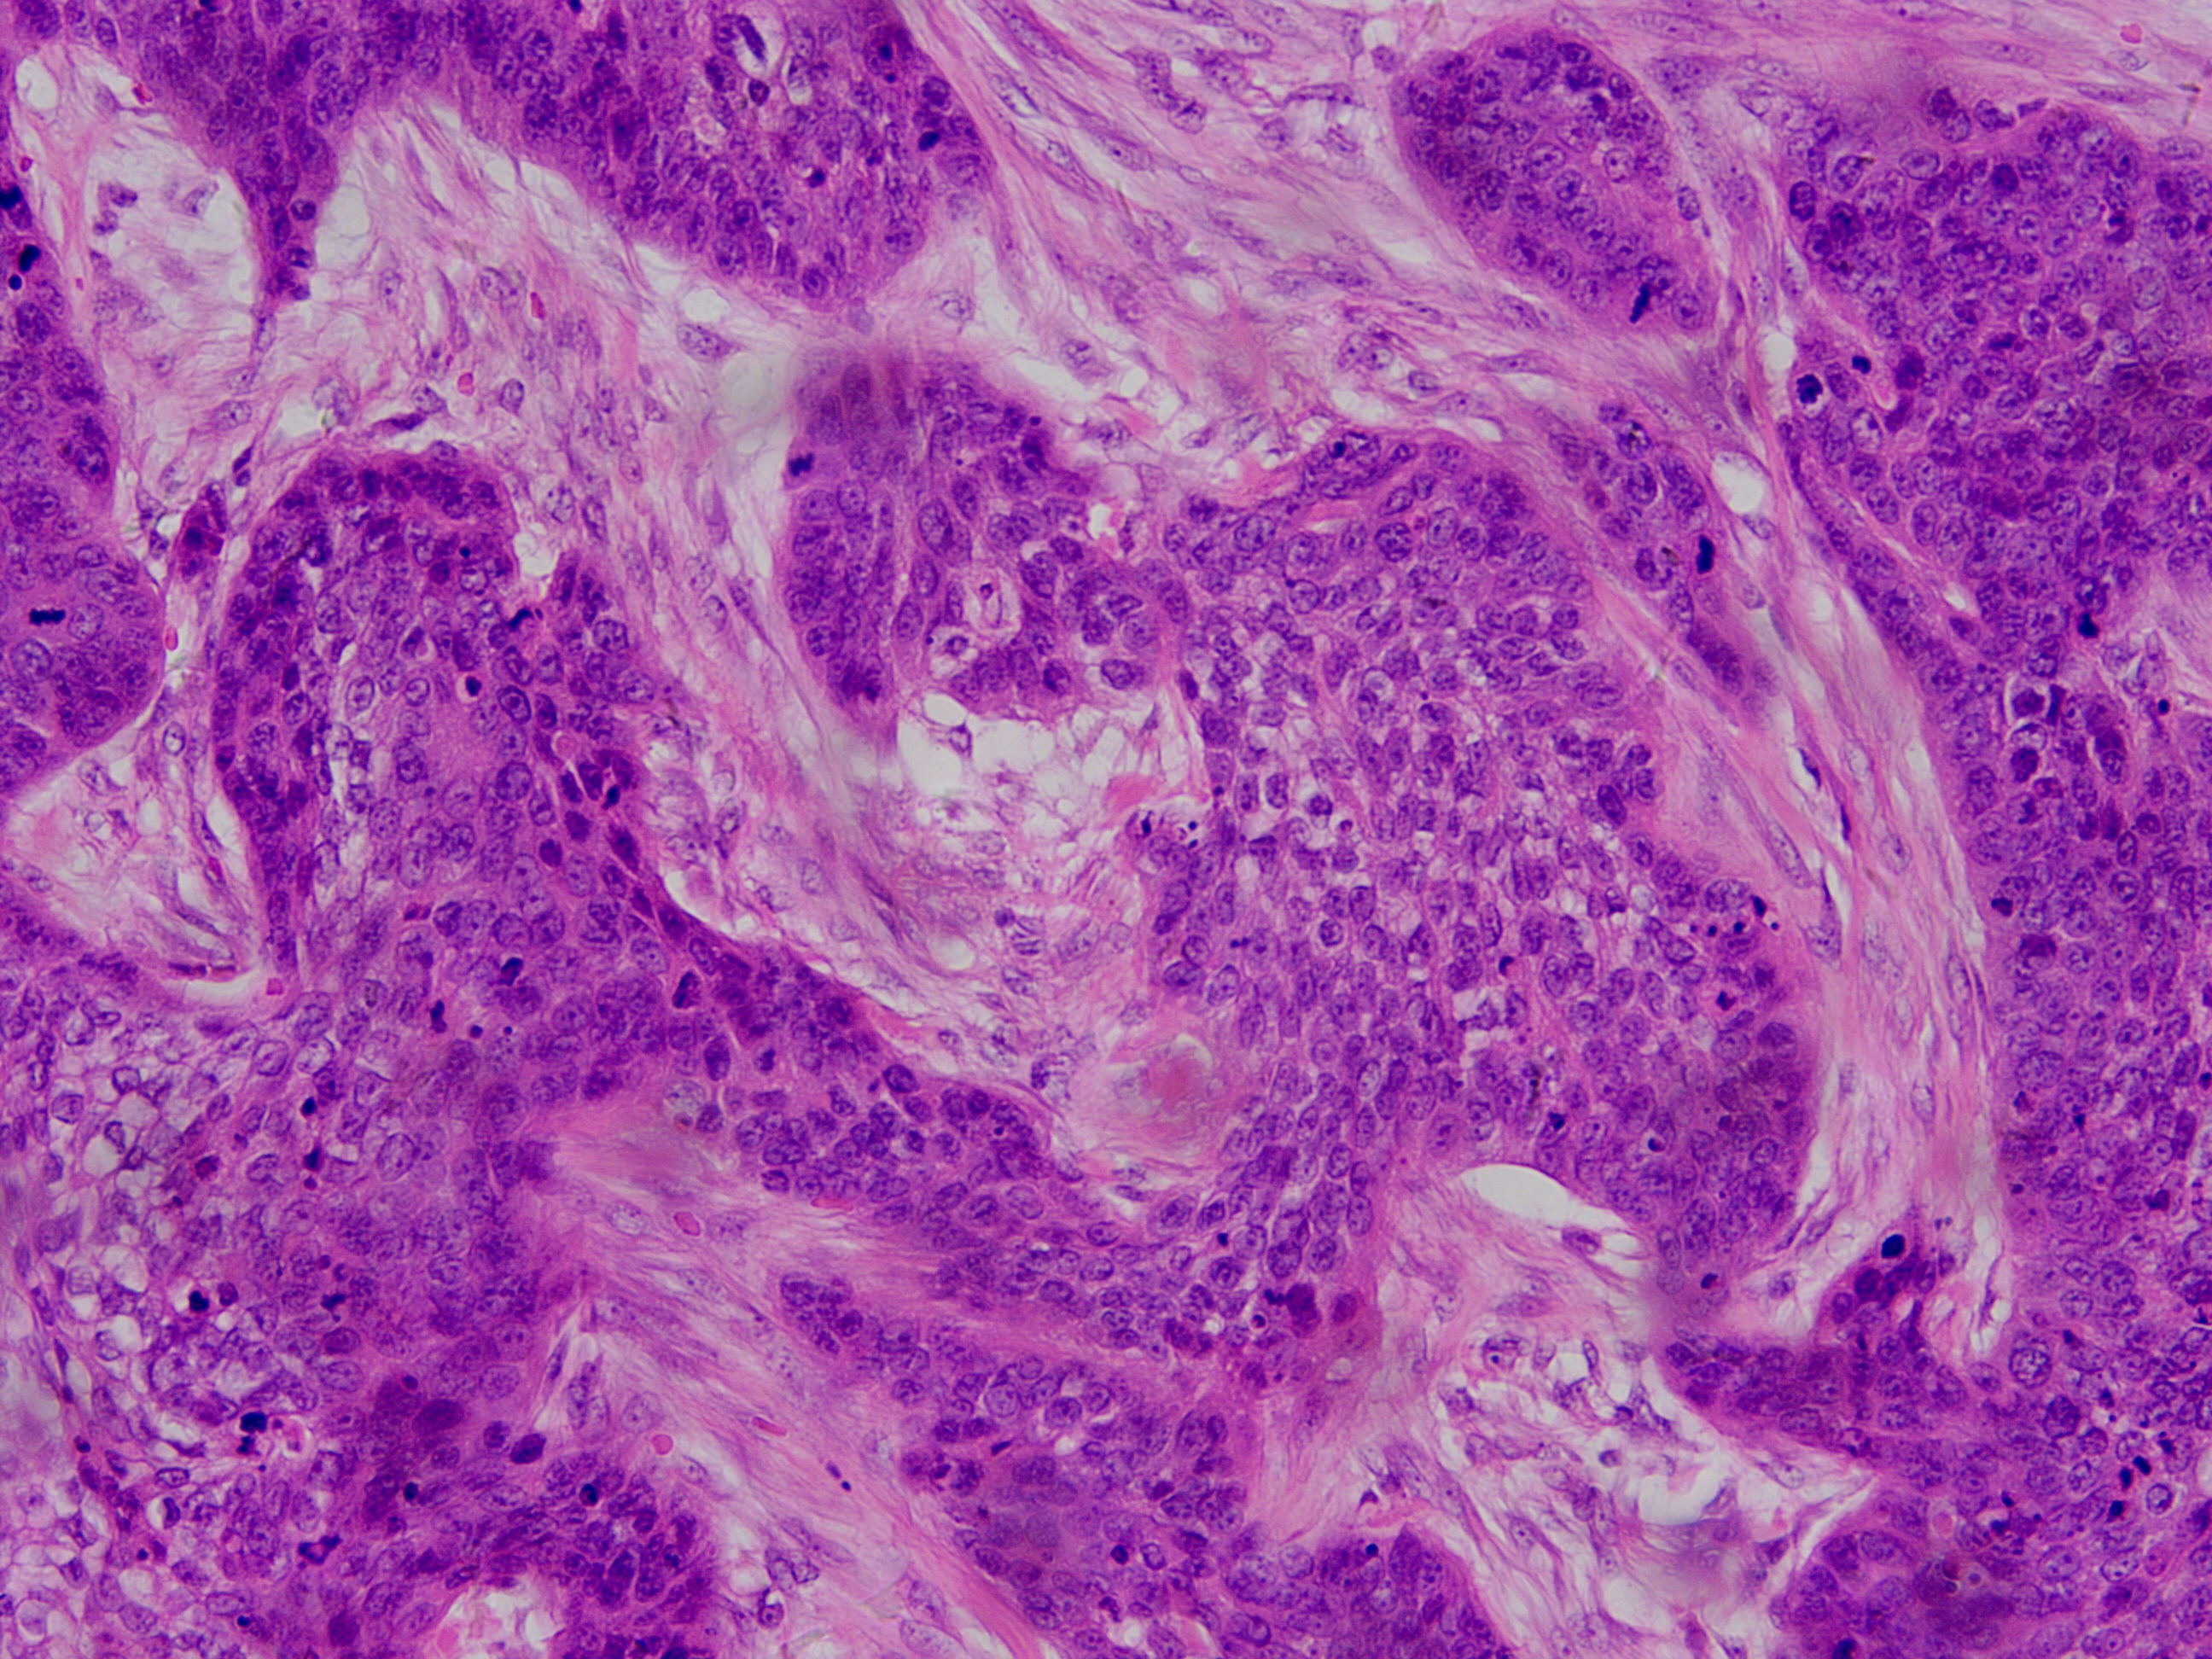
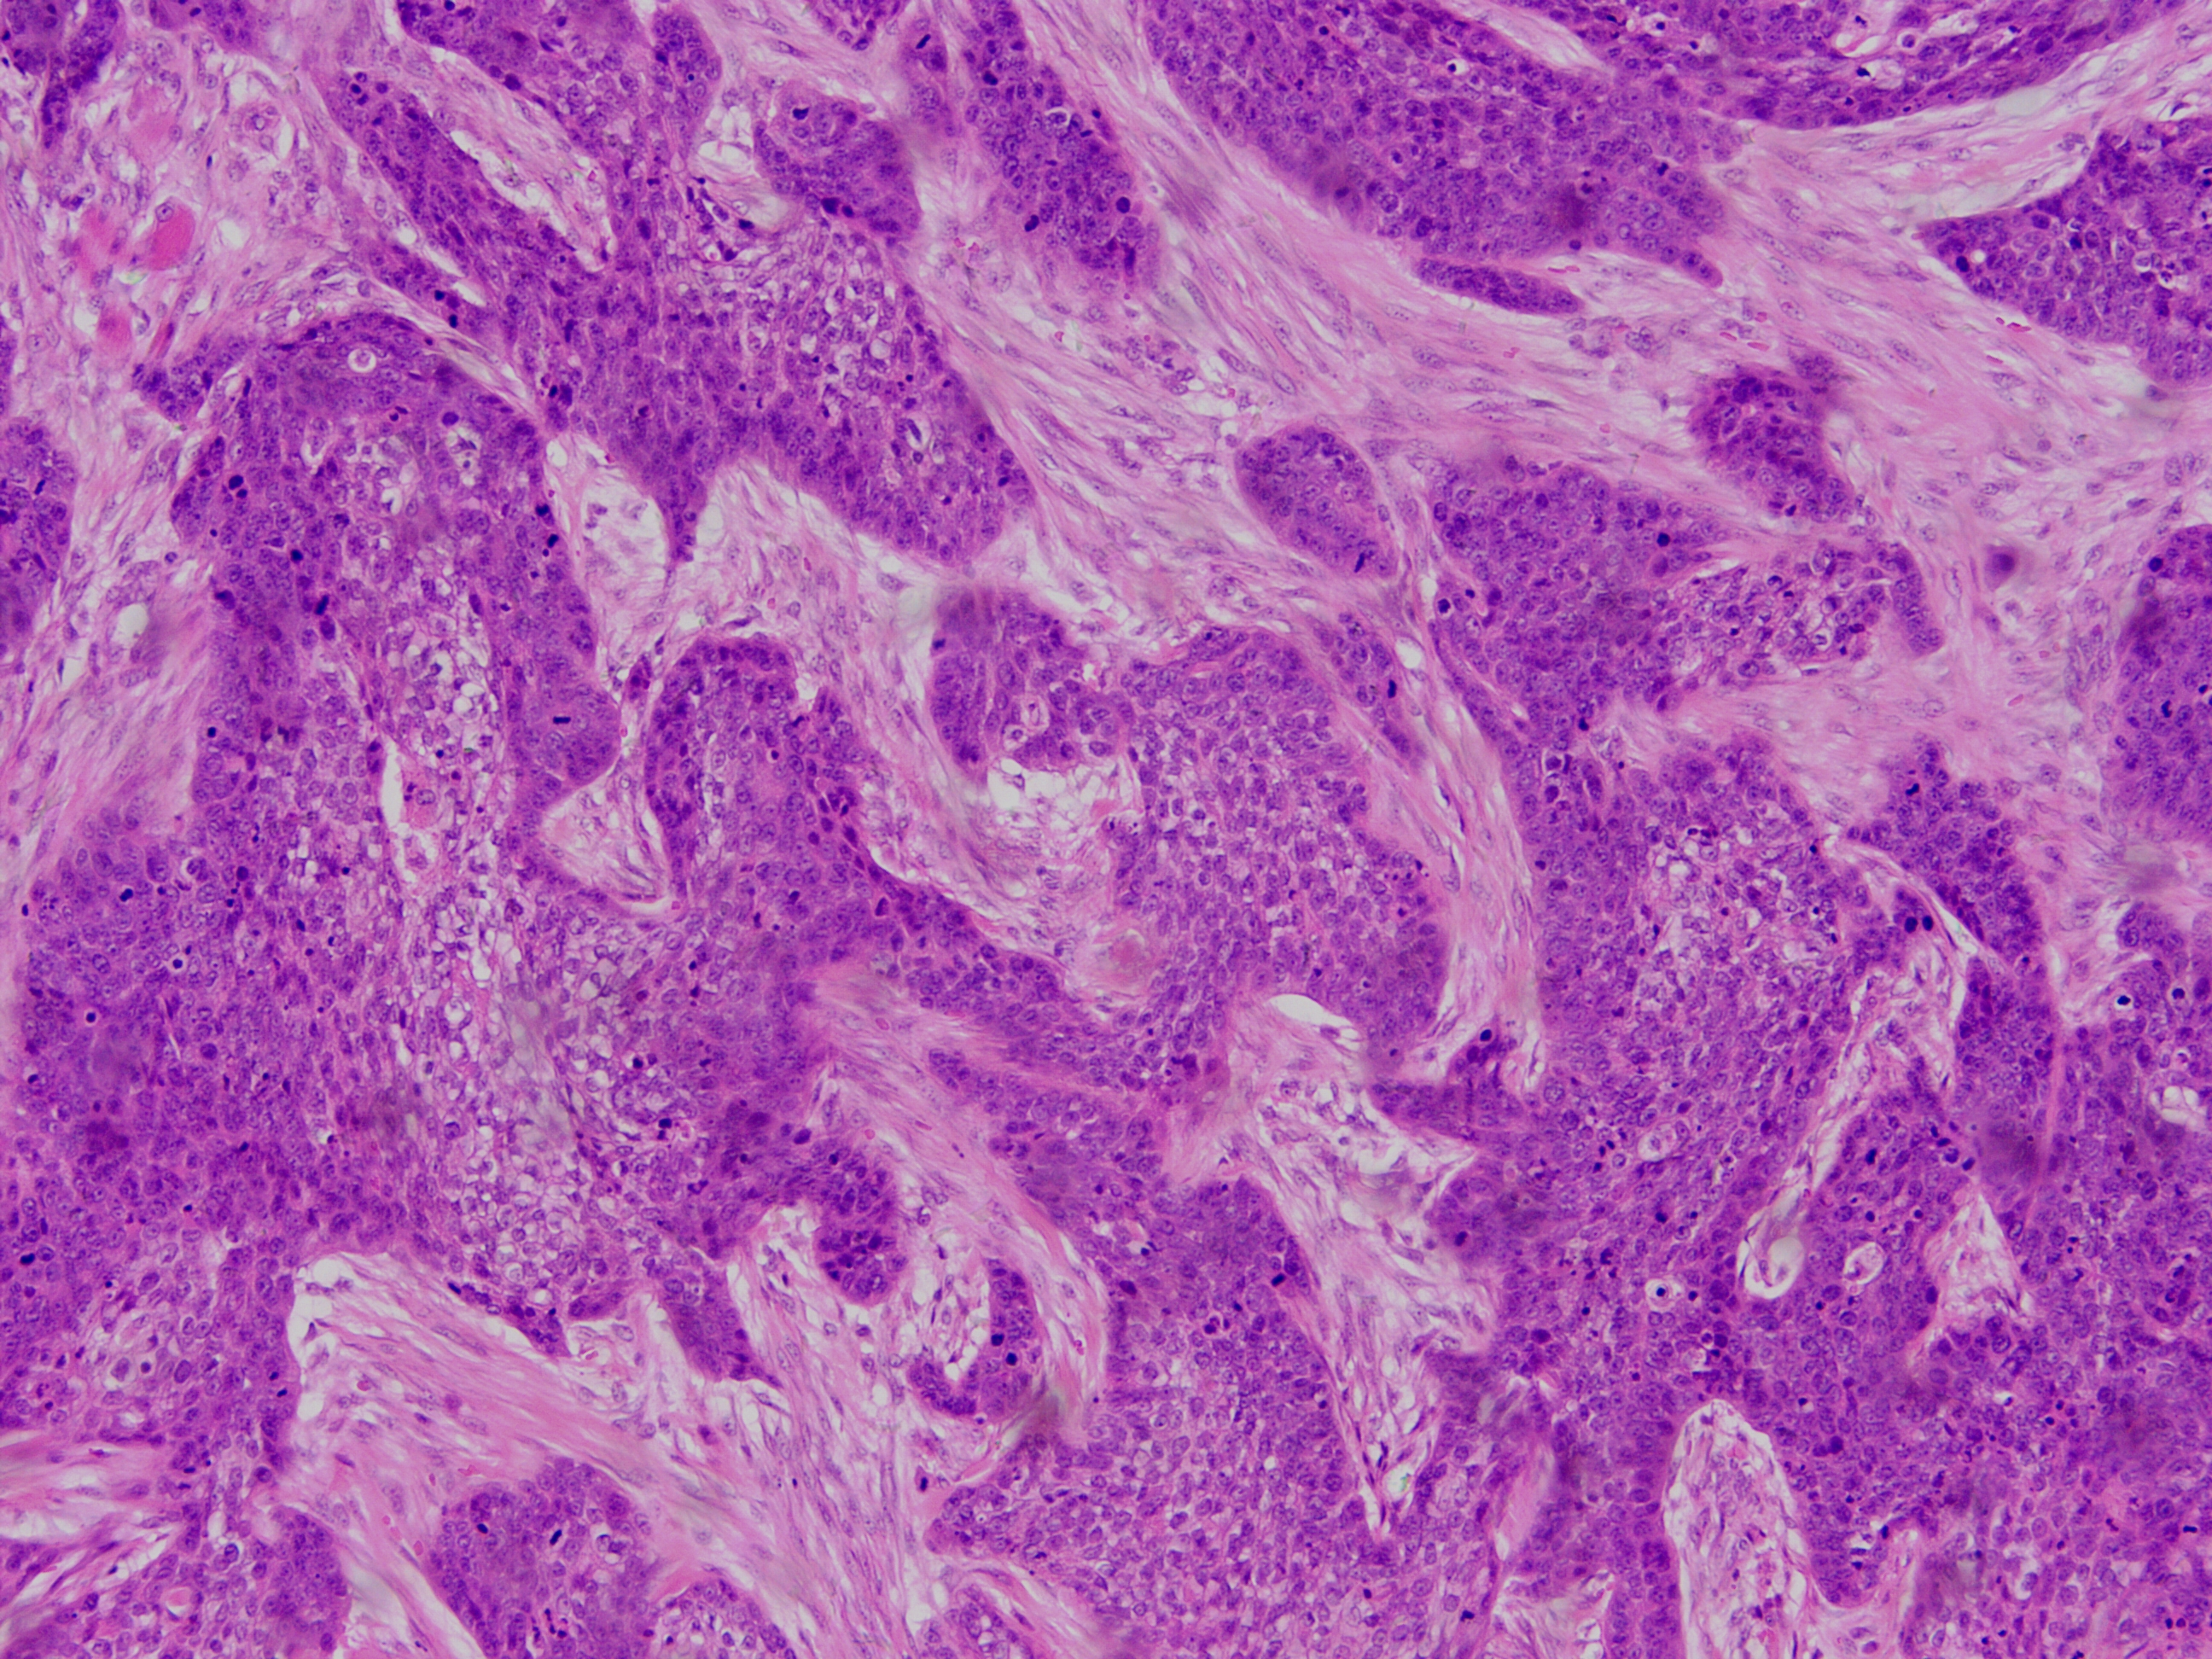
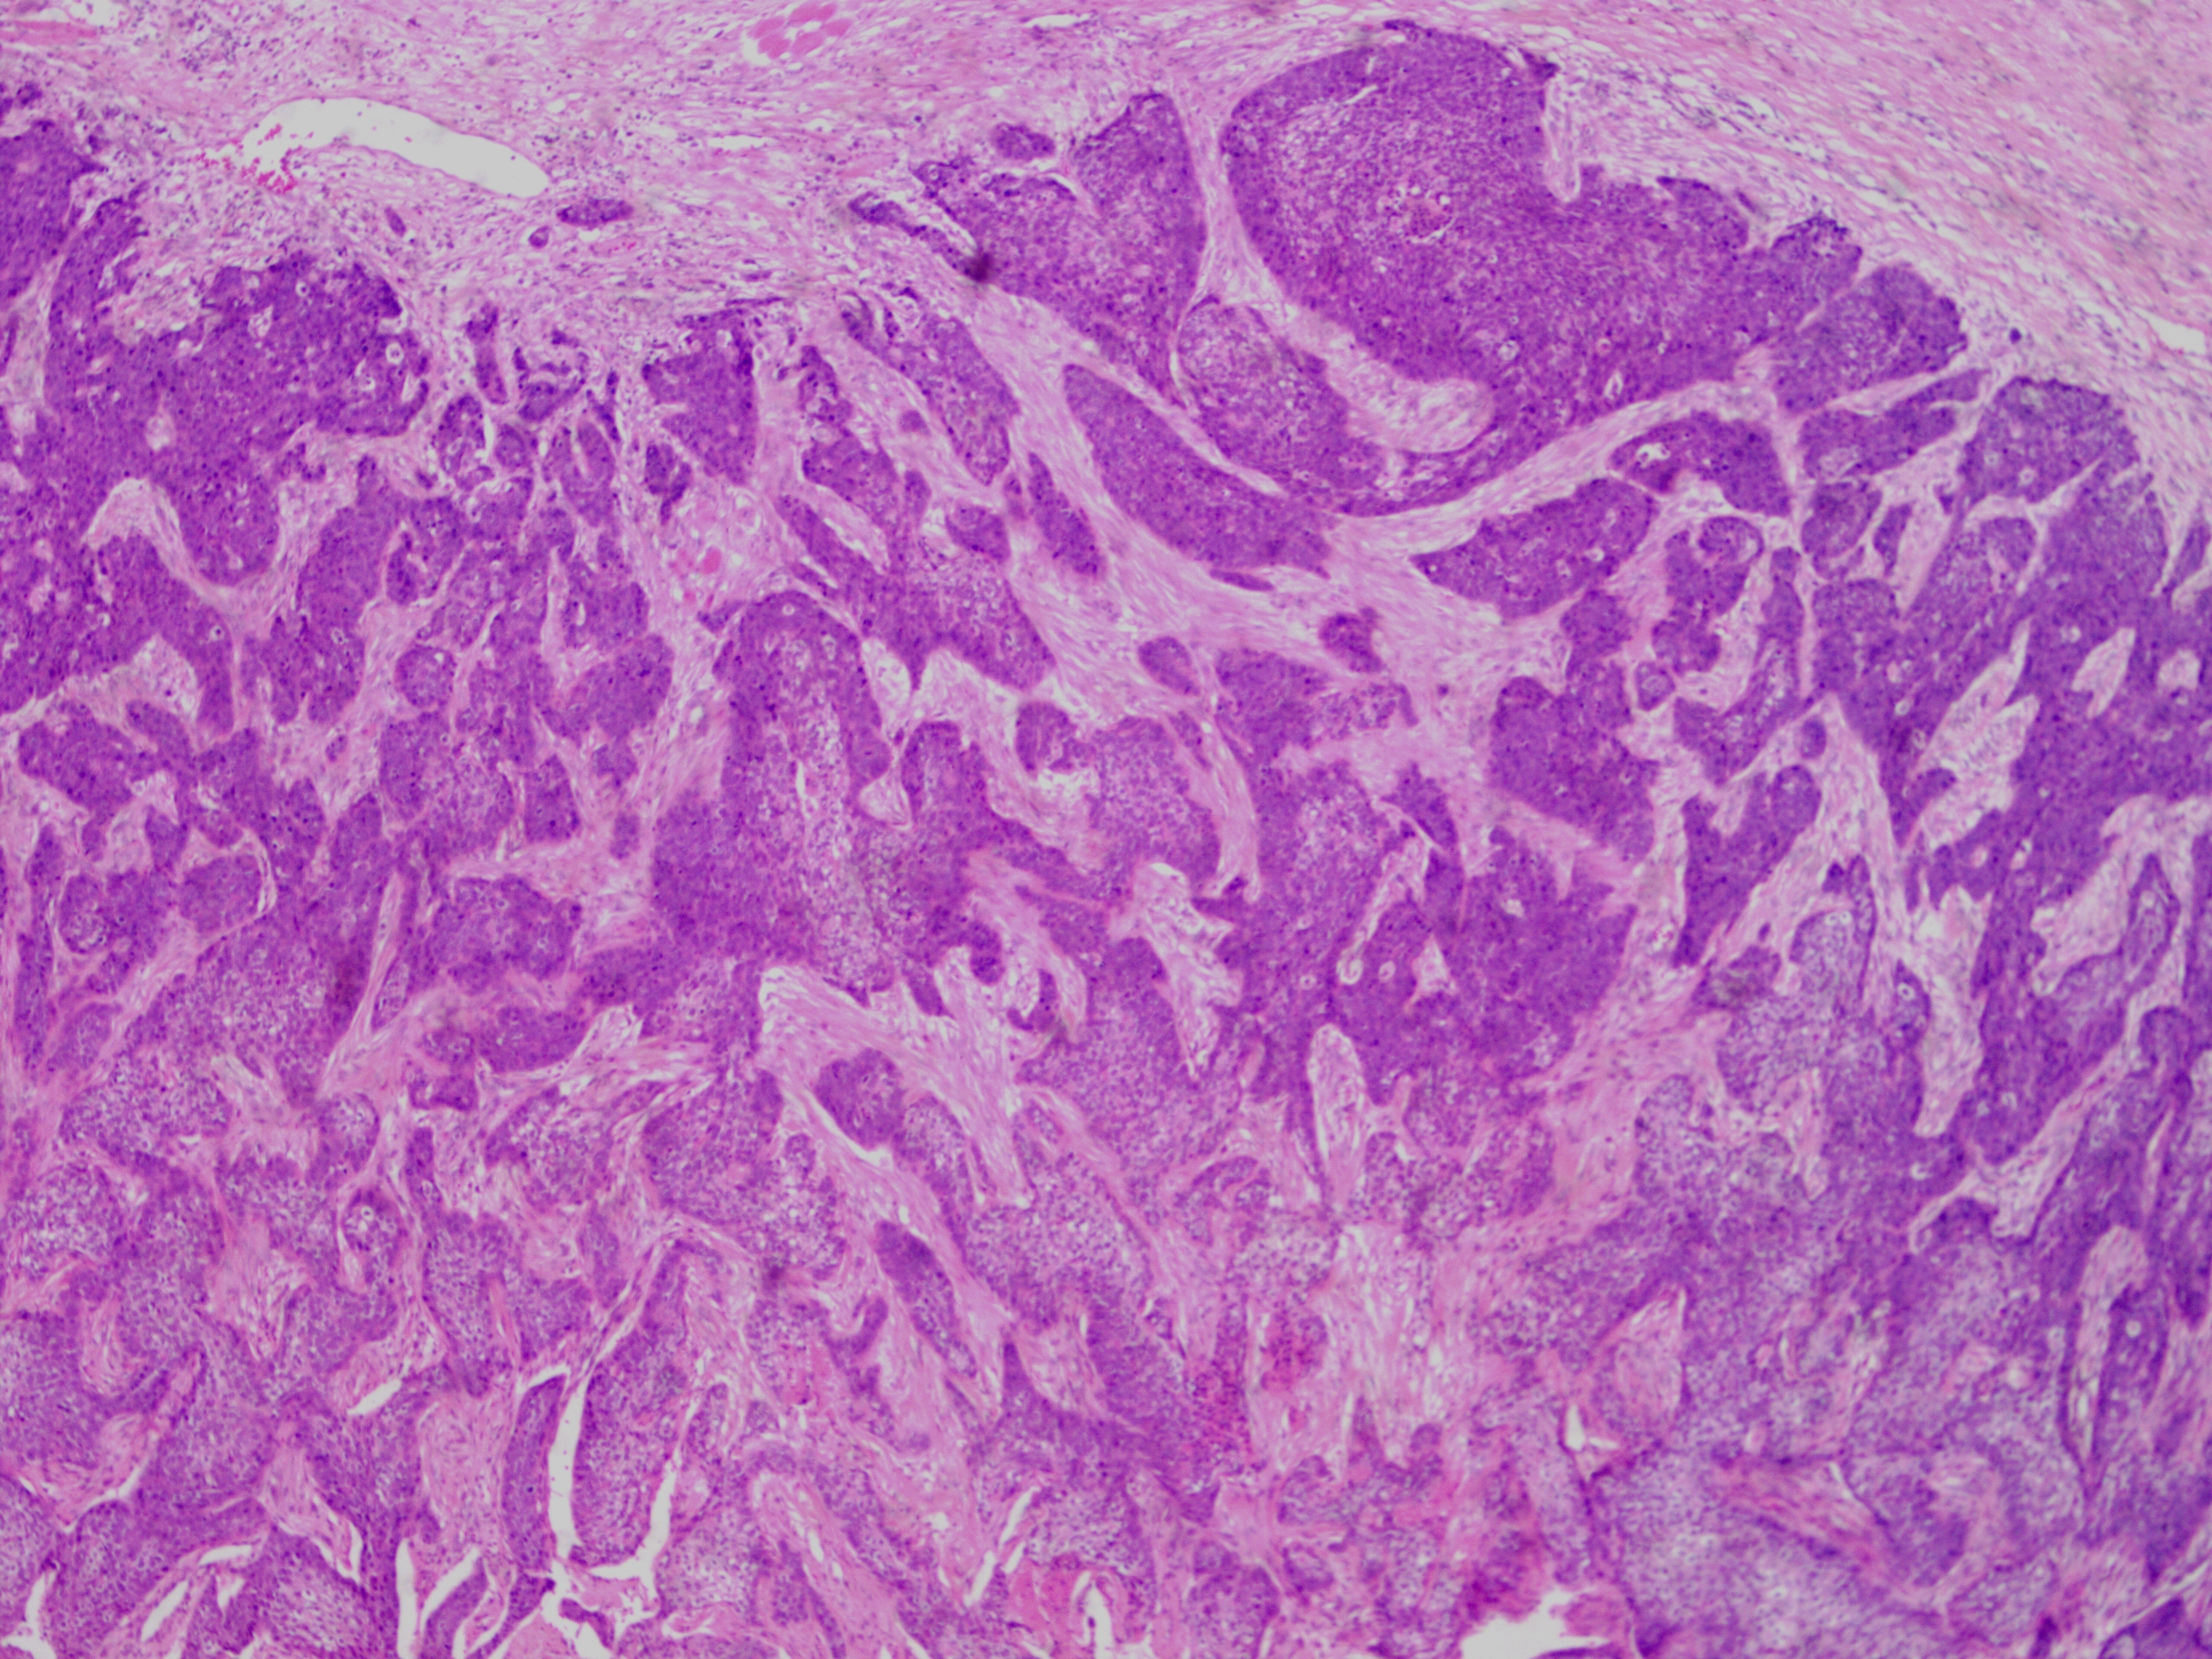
Light microscopy, hematoxylin and eosin stain, tissue from the gingiva or jaw. In view is the central part of the tumor at ×200, ×100 and ×40, in that order.
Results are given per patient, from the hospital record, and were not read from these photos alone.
Diagnosis: squamous cell carcinoma
Tumor differentiation: poorly differentiated
Perineural invasion (PNI): not recorded
Vascular invasion: recorded
Metastasis to head and neck lymph nodes: recorded
Surgical margin: clear of tumor